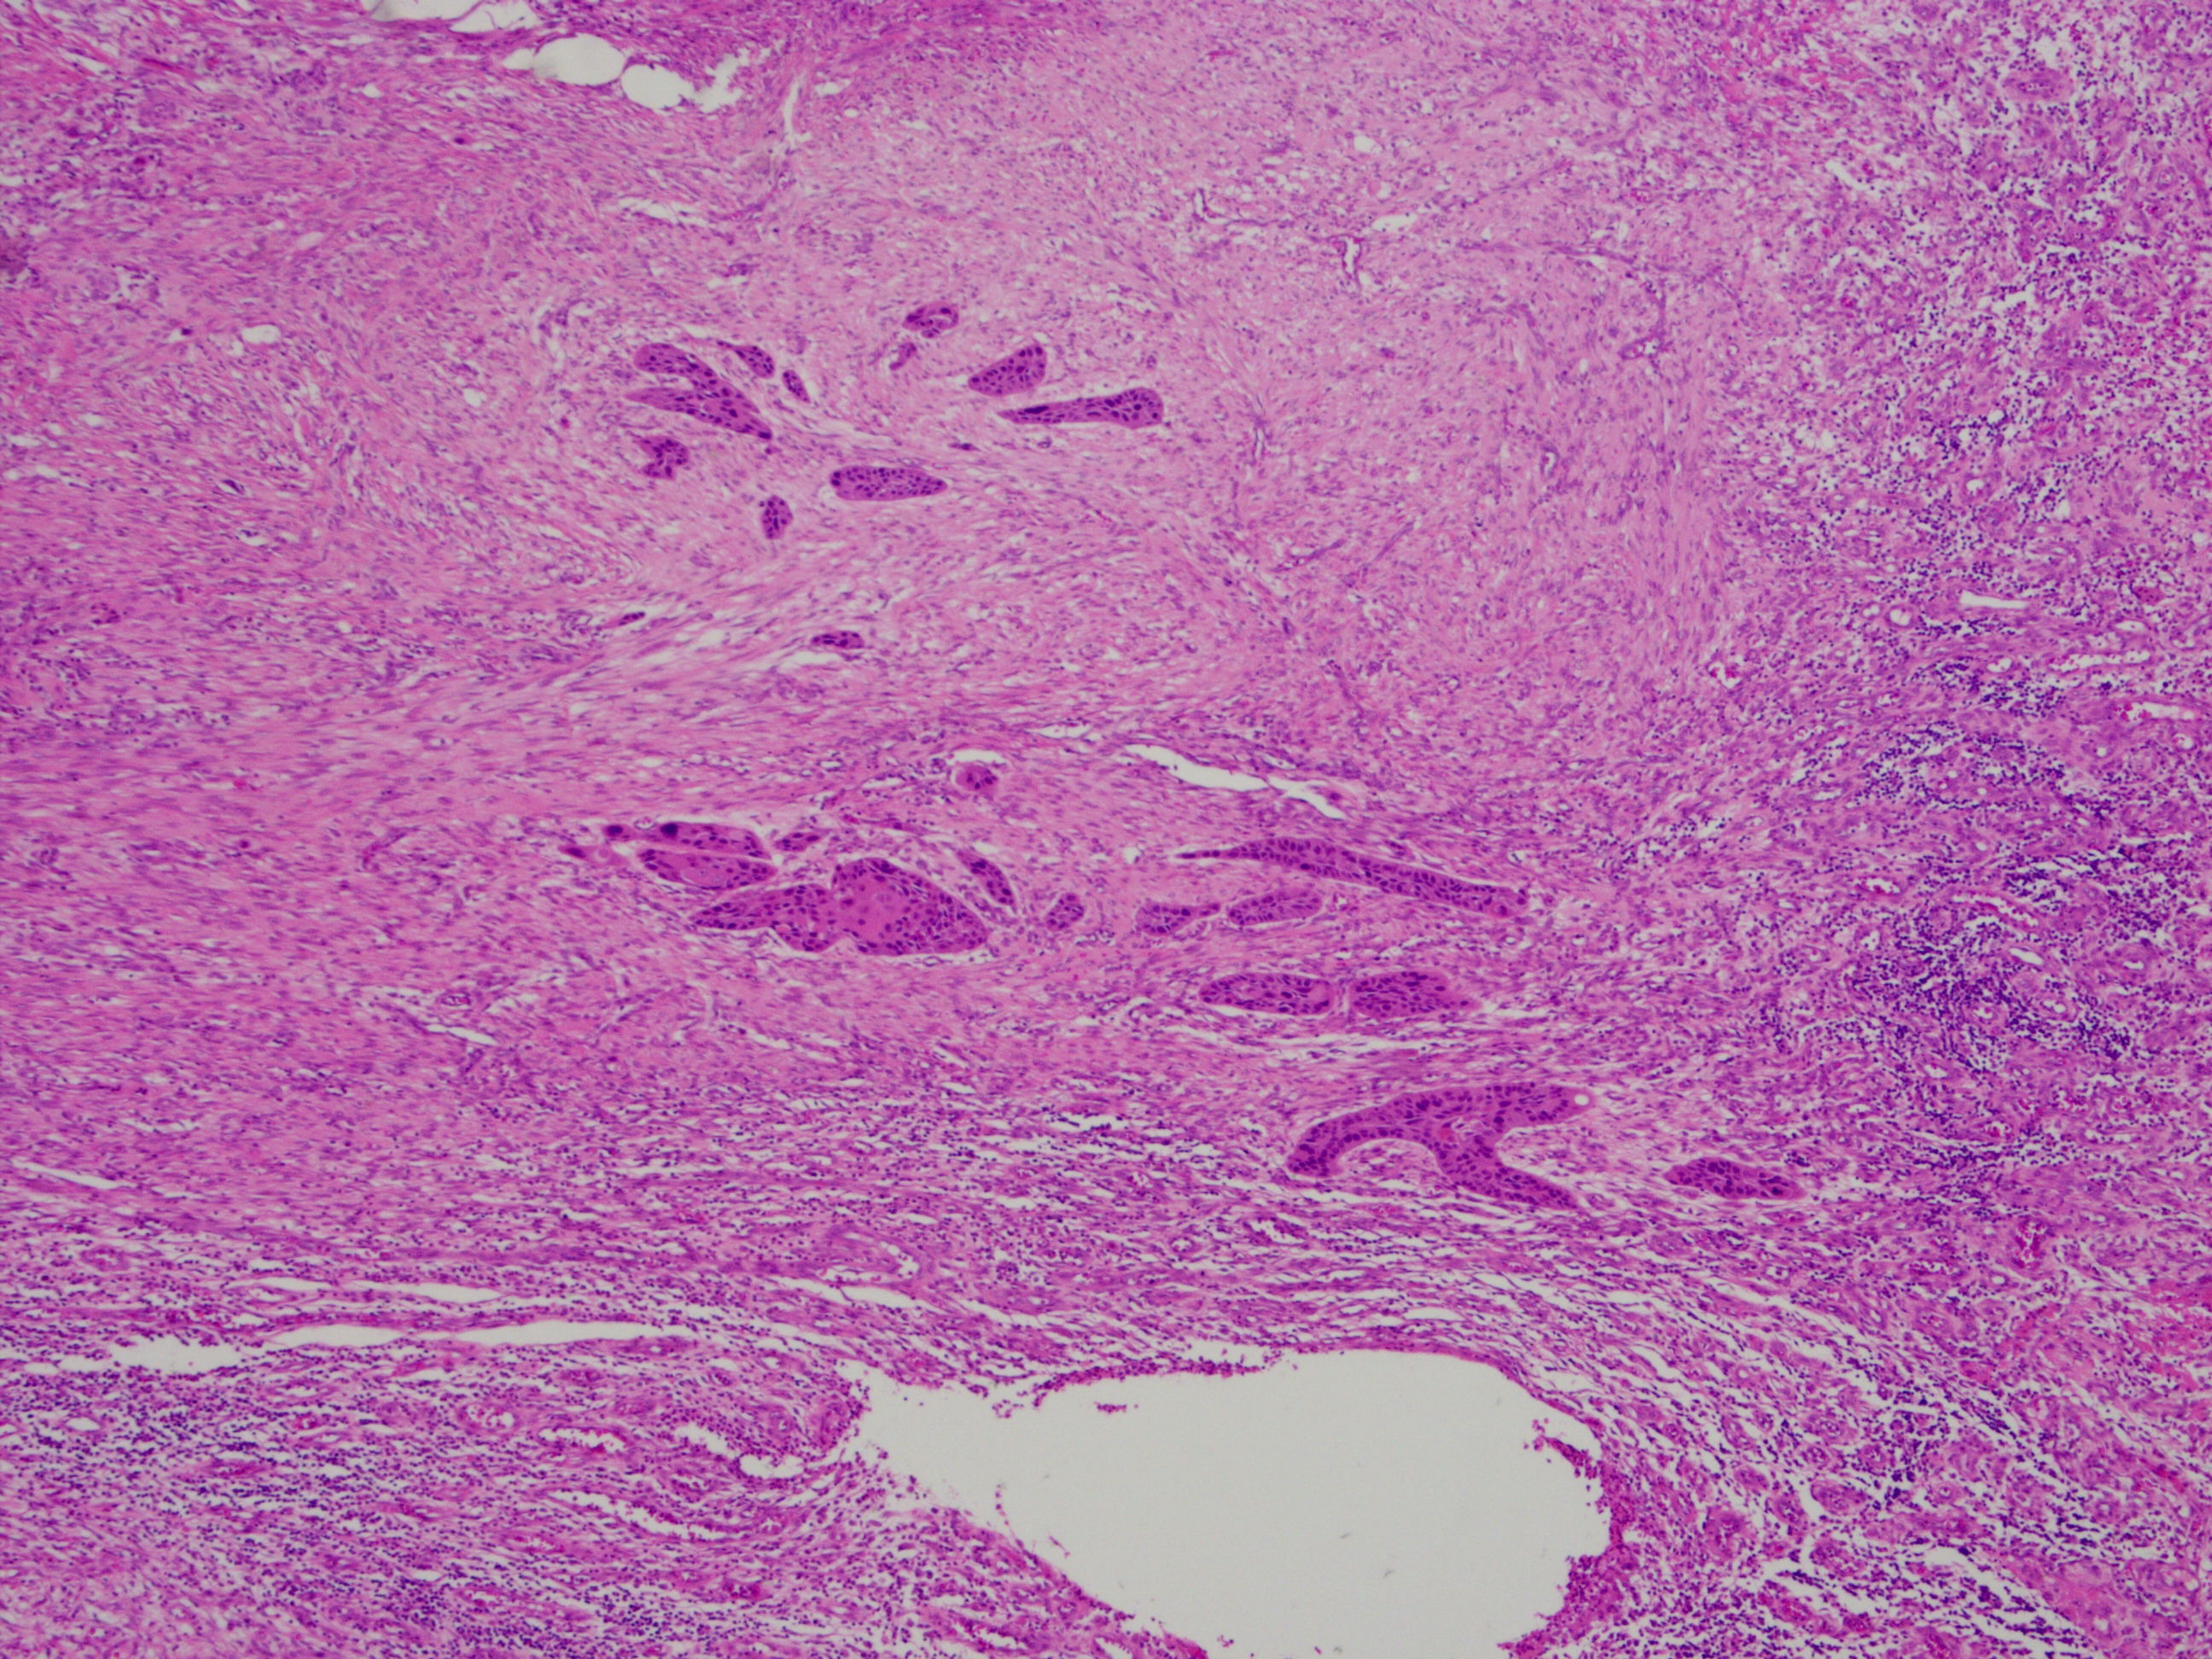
Figure 1. H&E, ×40.
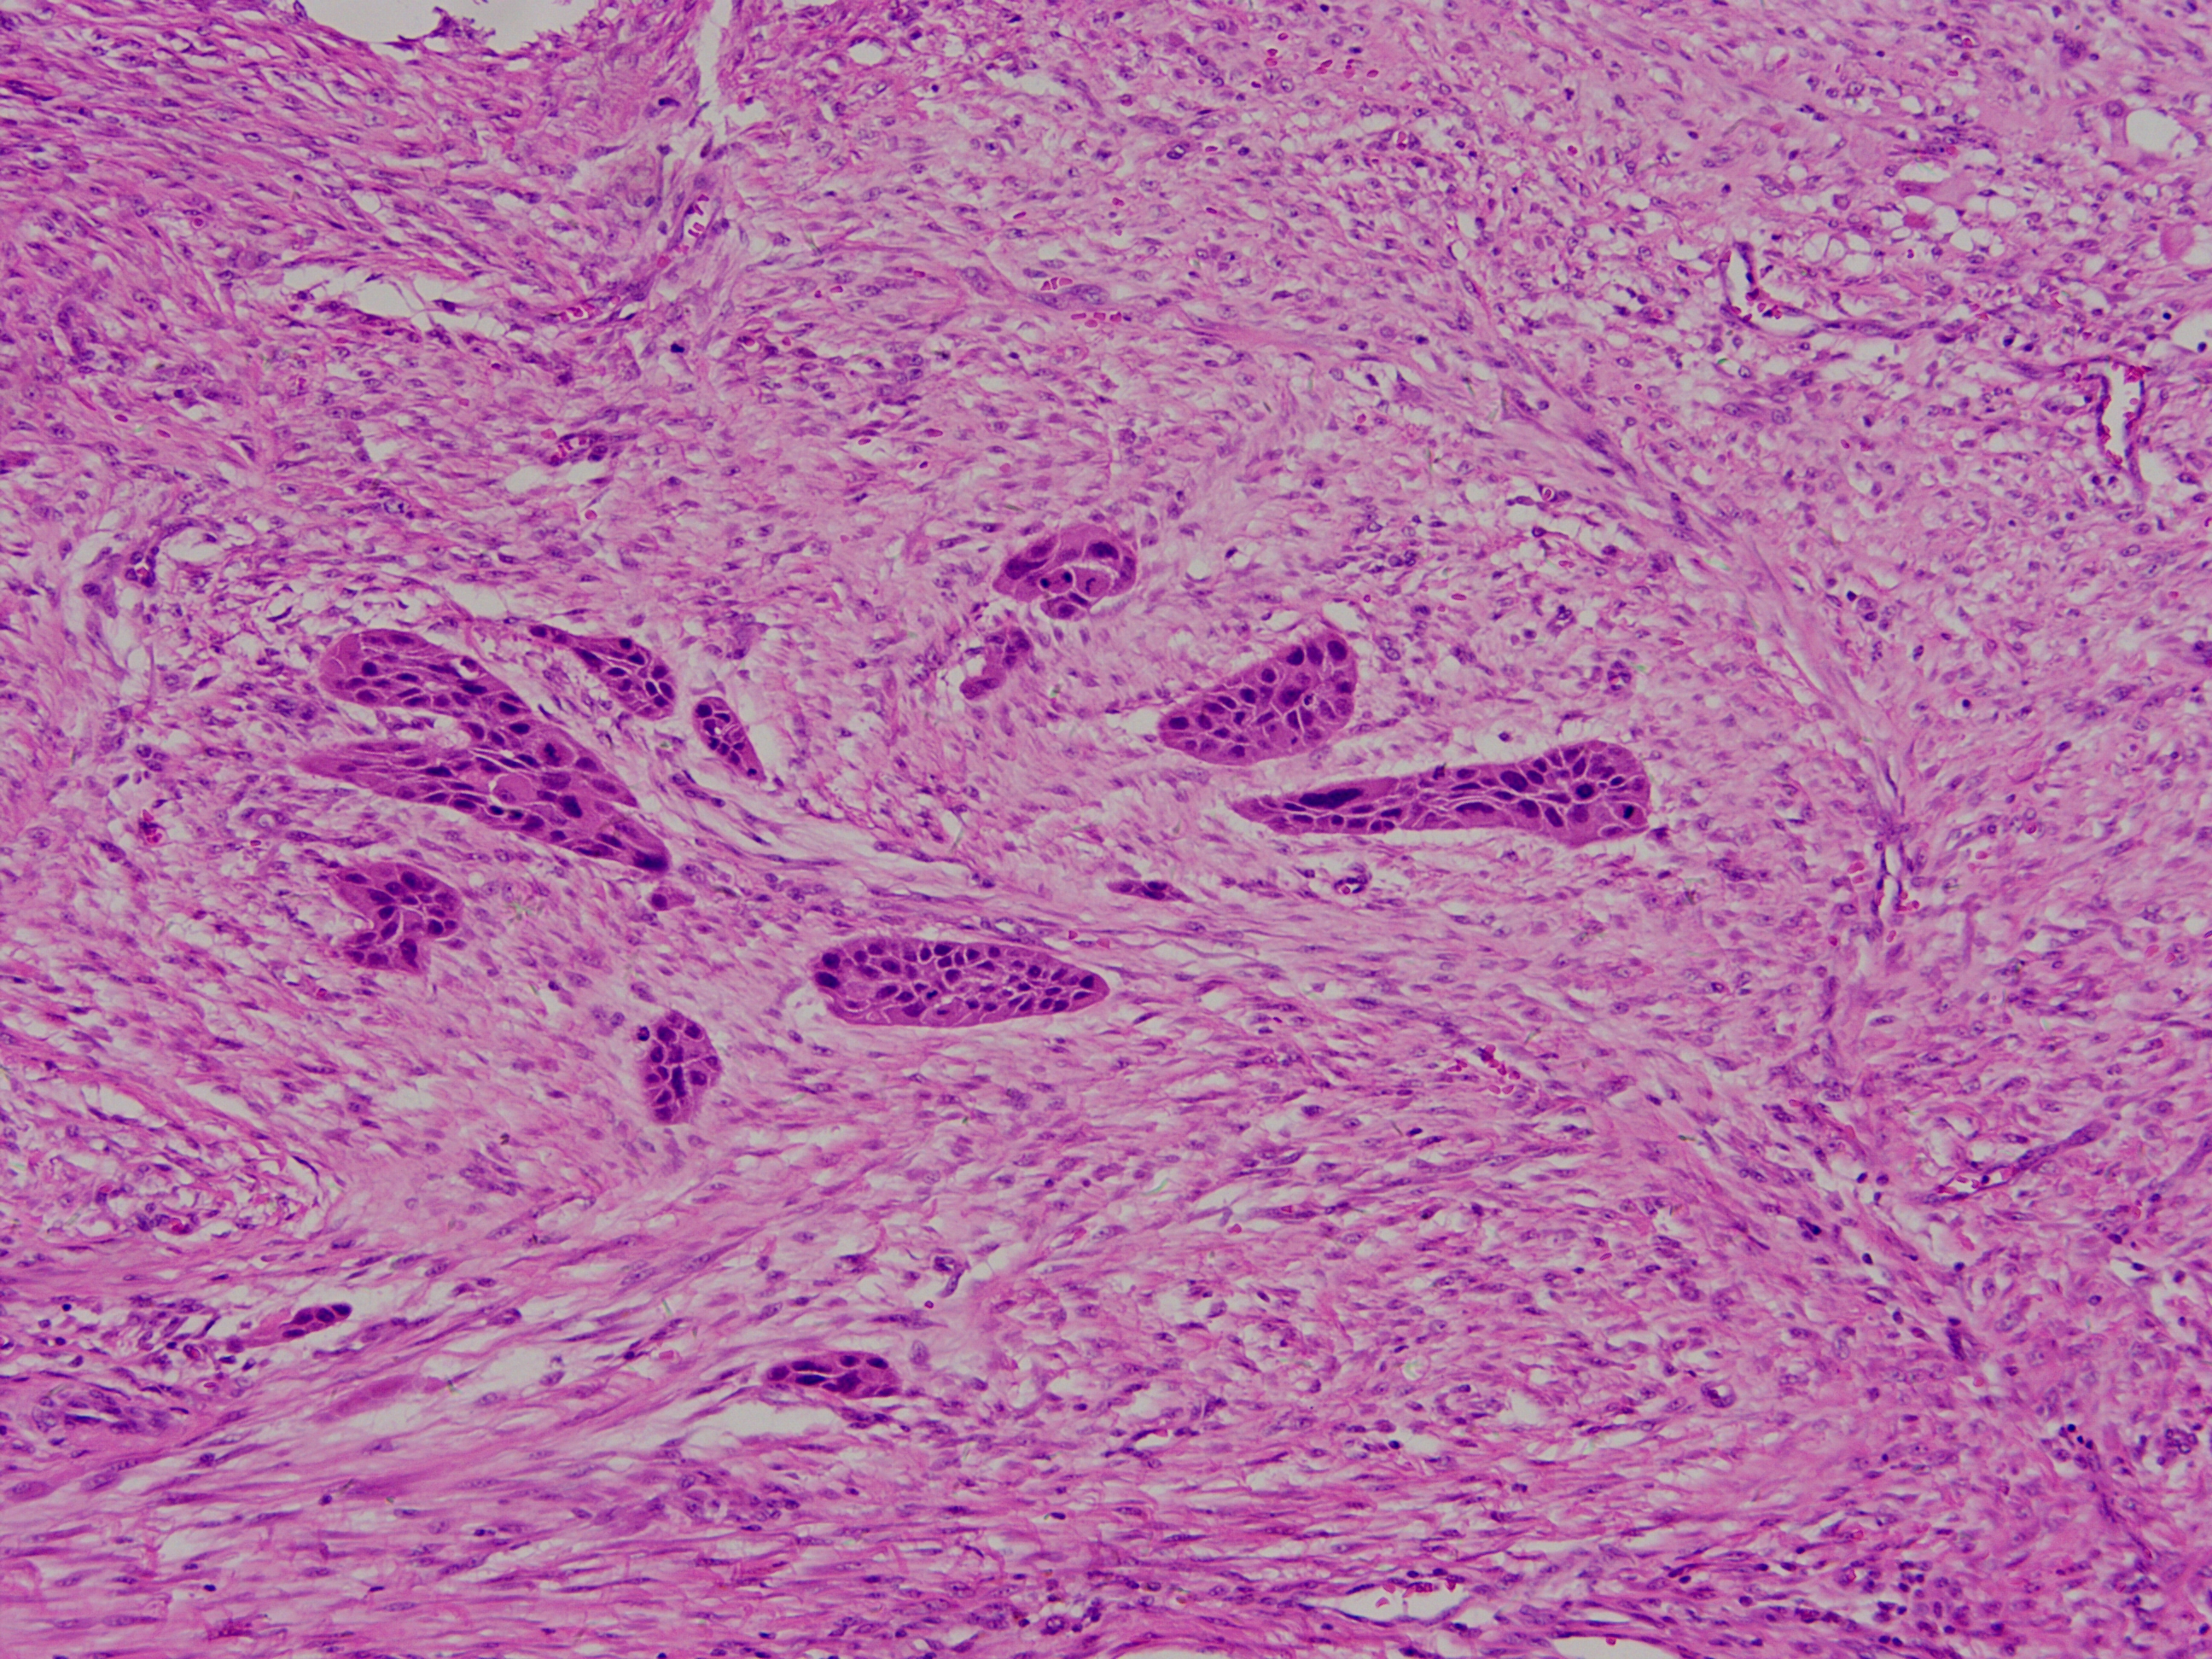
Figure 2. H&E, ×100.
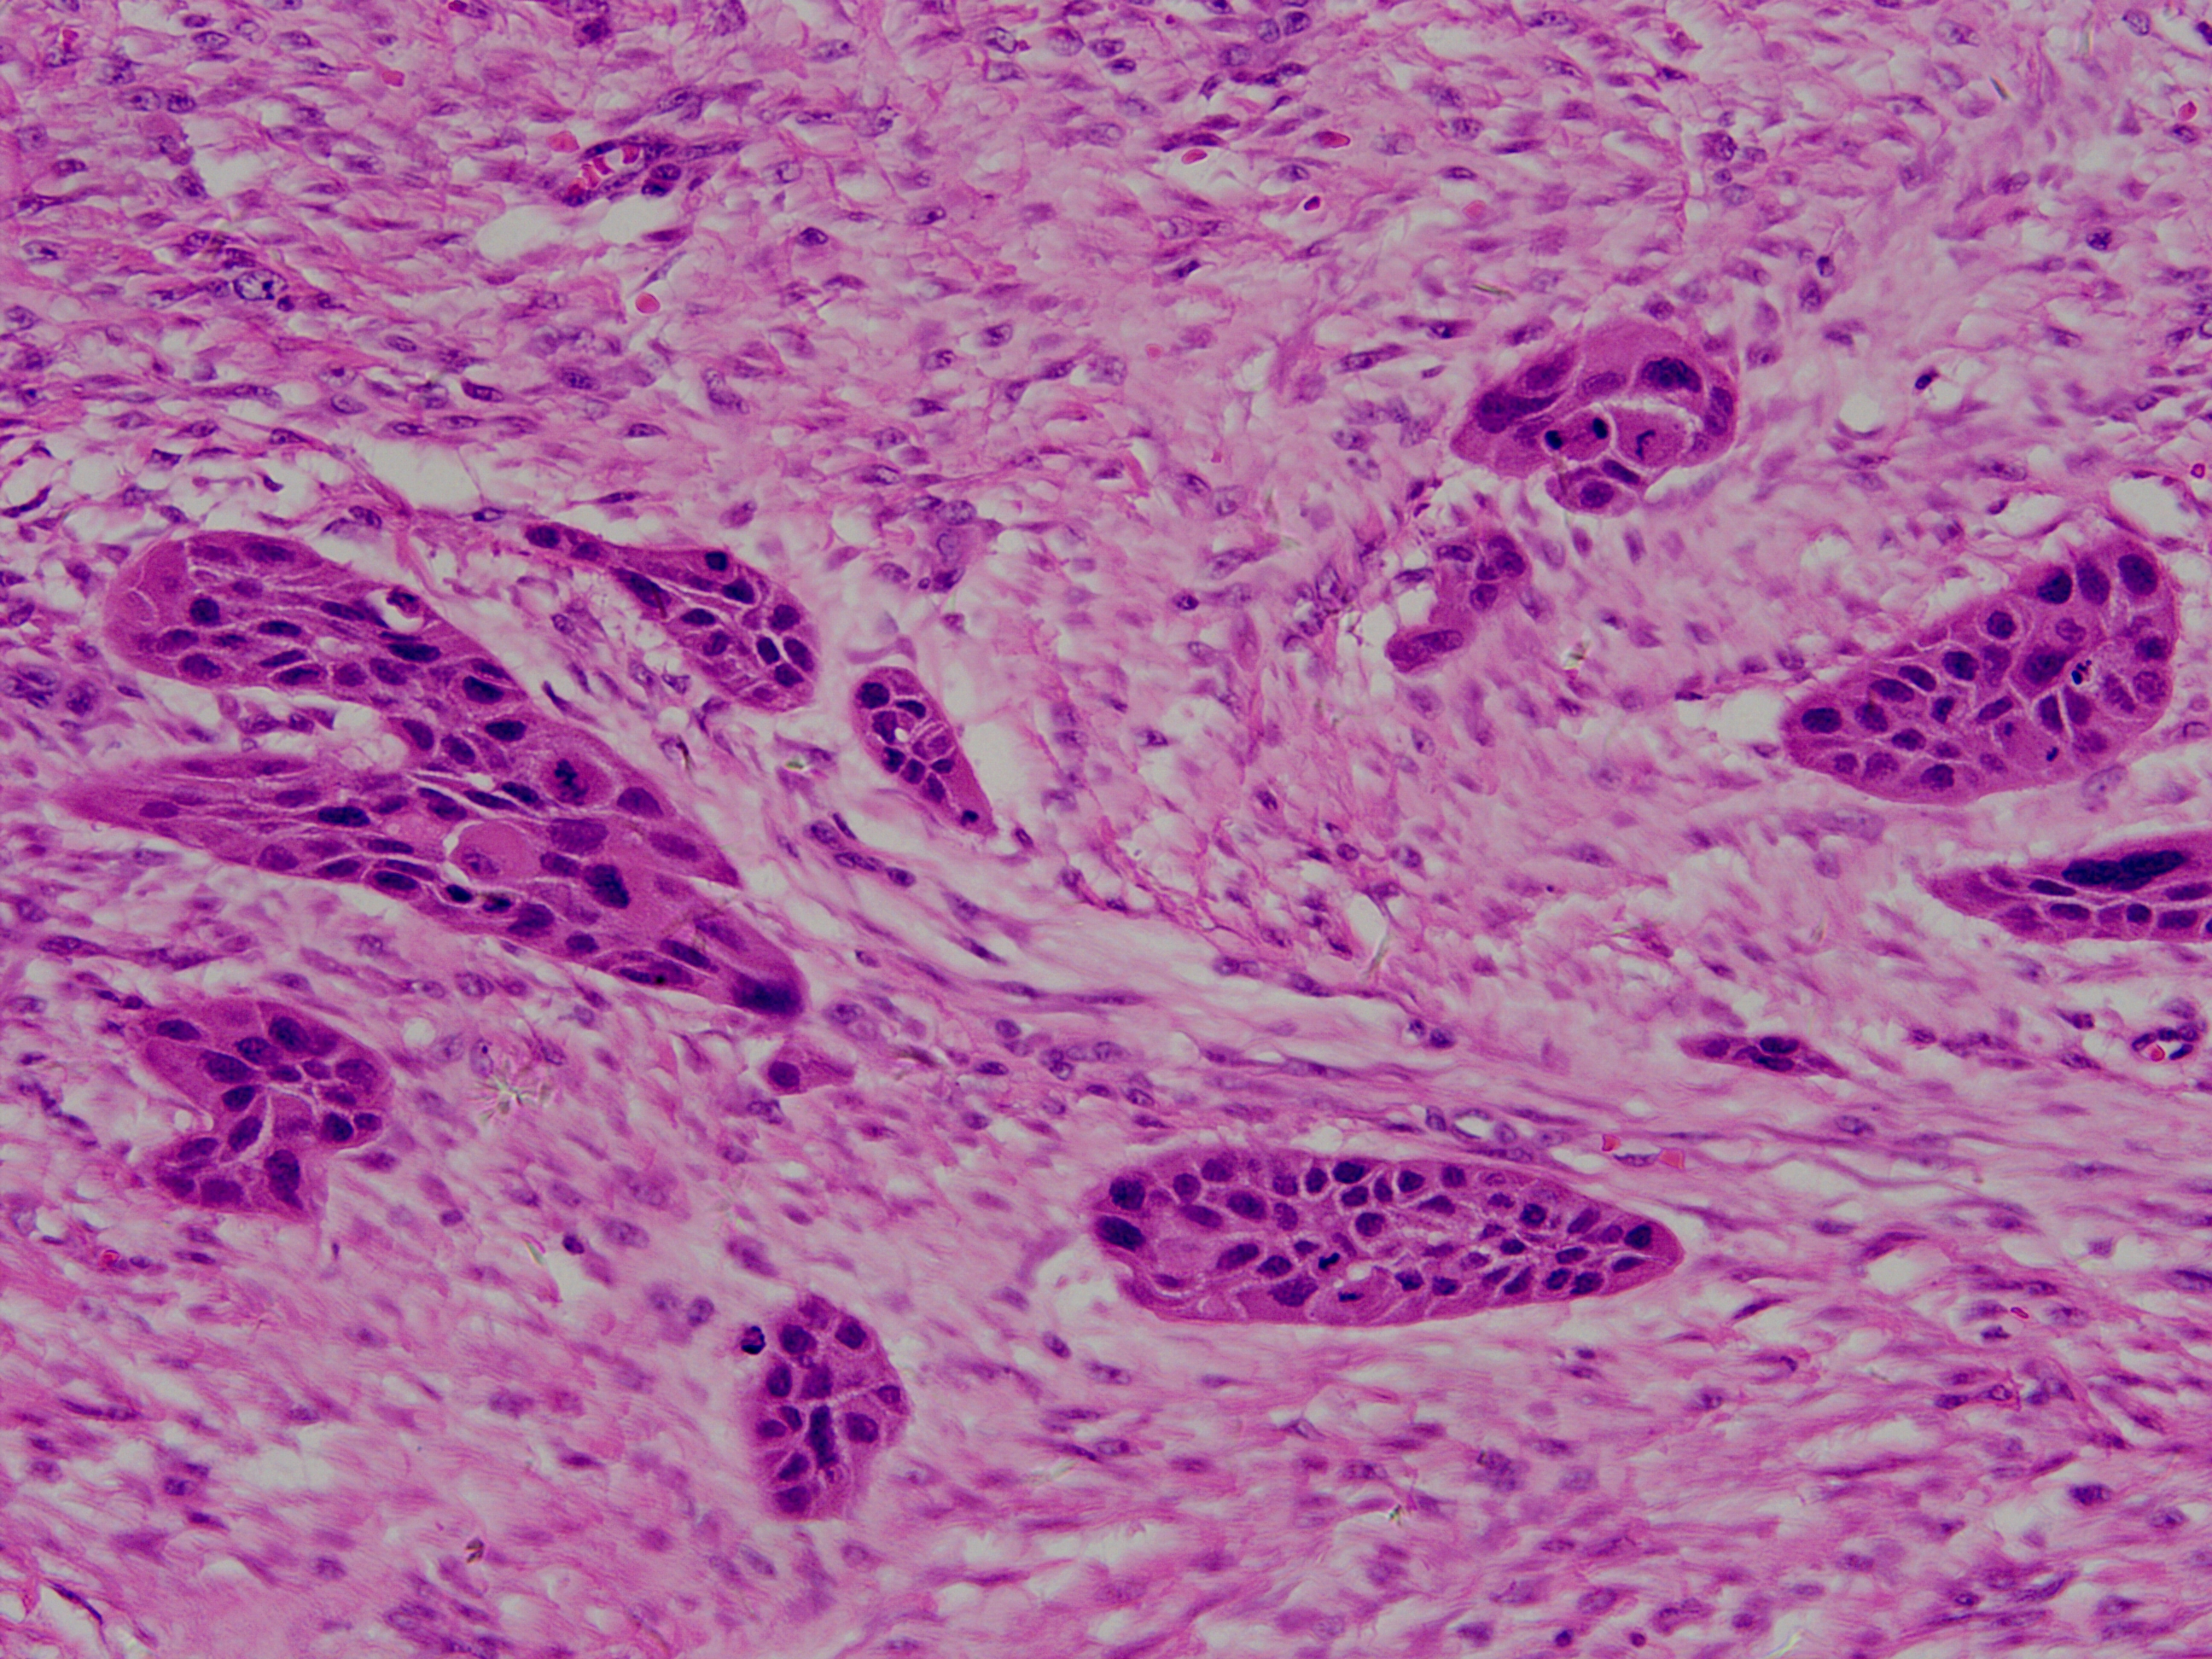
Figure 3. H&E, ×200.
Histology of a lesion of the tongue (H&E). The pathologist photographed the lesion.
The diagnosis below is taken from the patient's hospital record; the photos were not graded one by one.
Diagnosis: oral squamous cell carcinoma
Differentiation: moderately differentiated